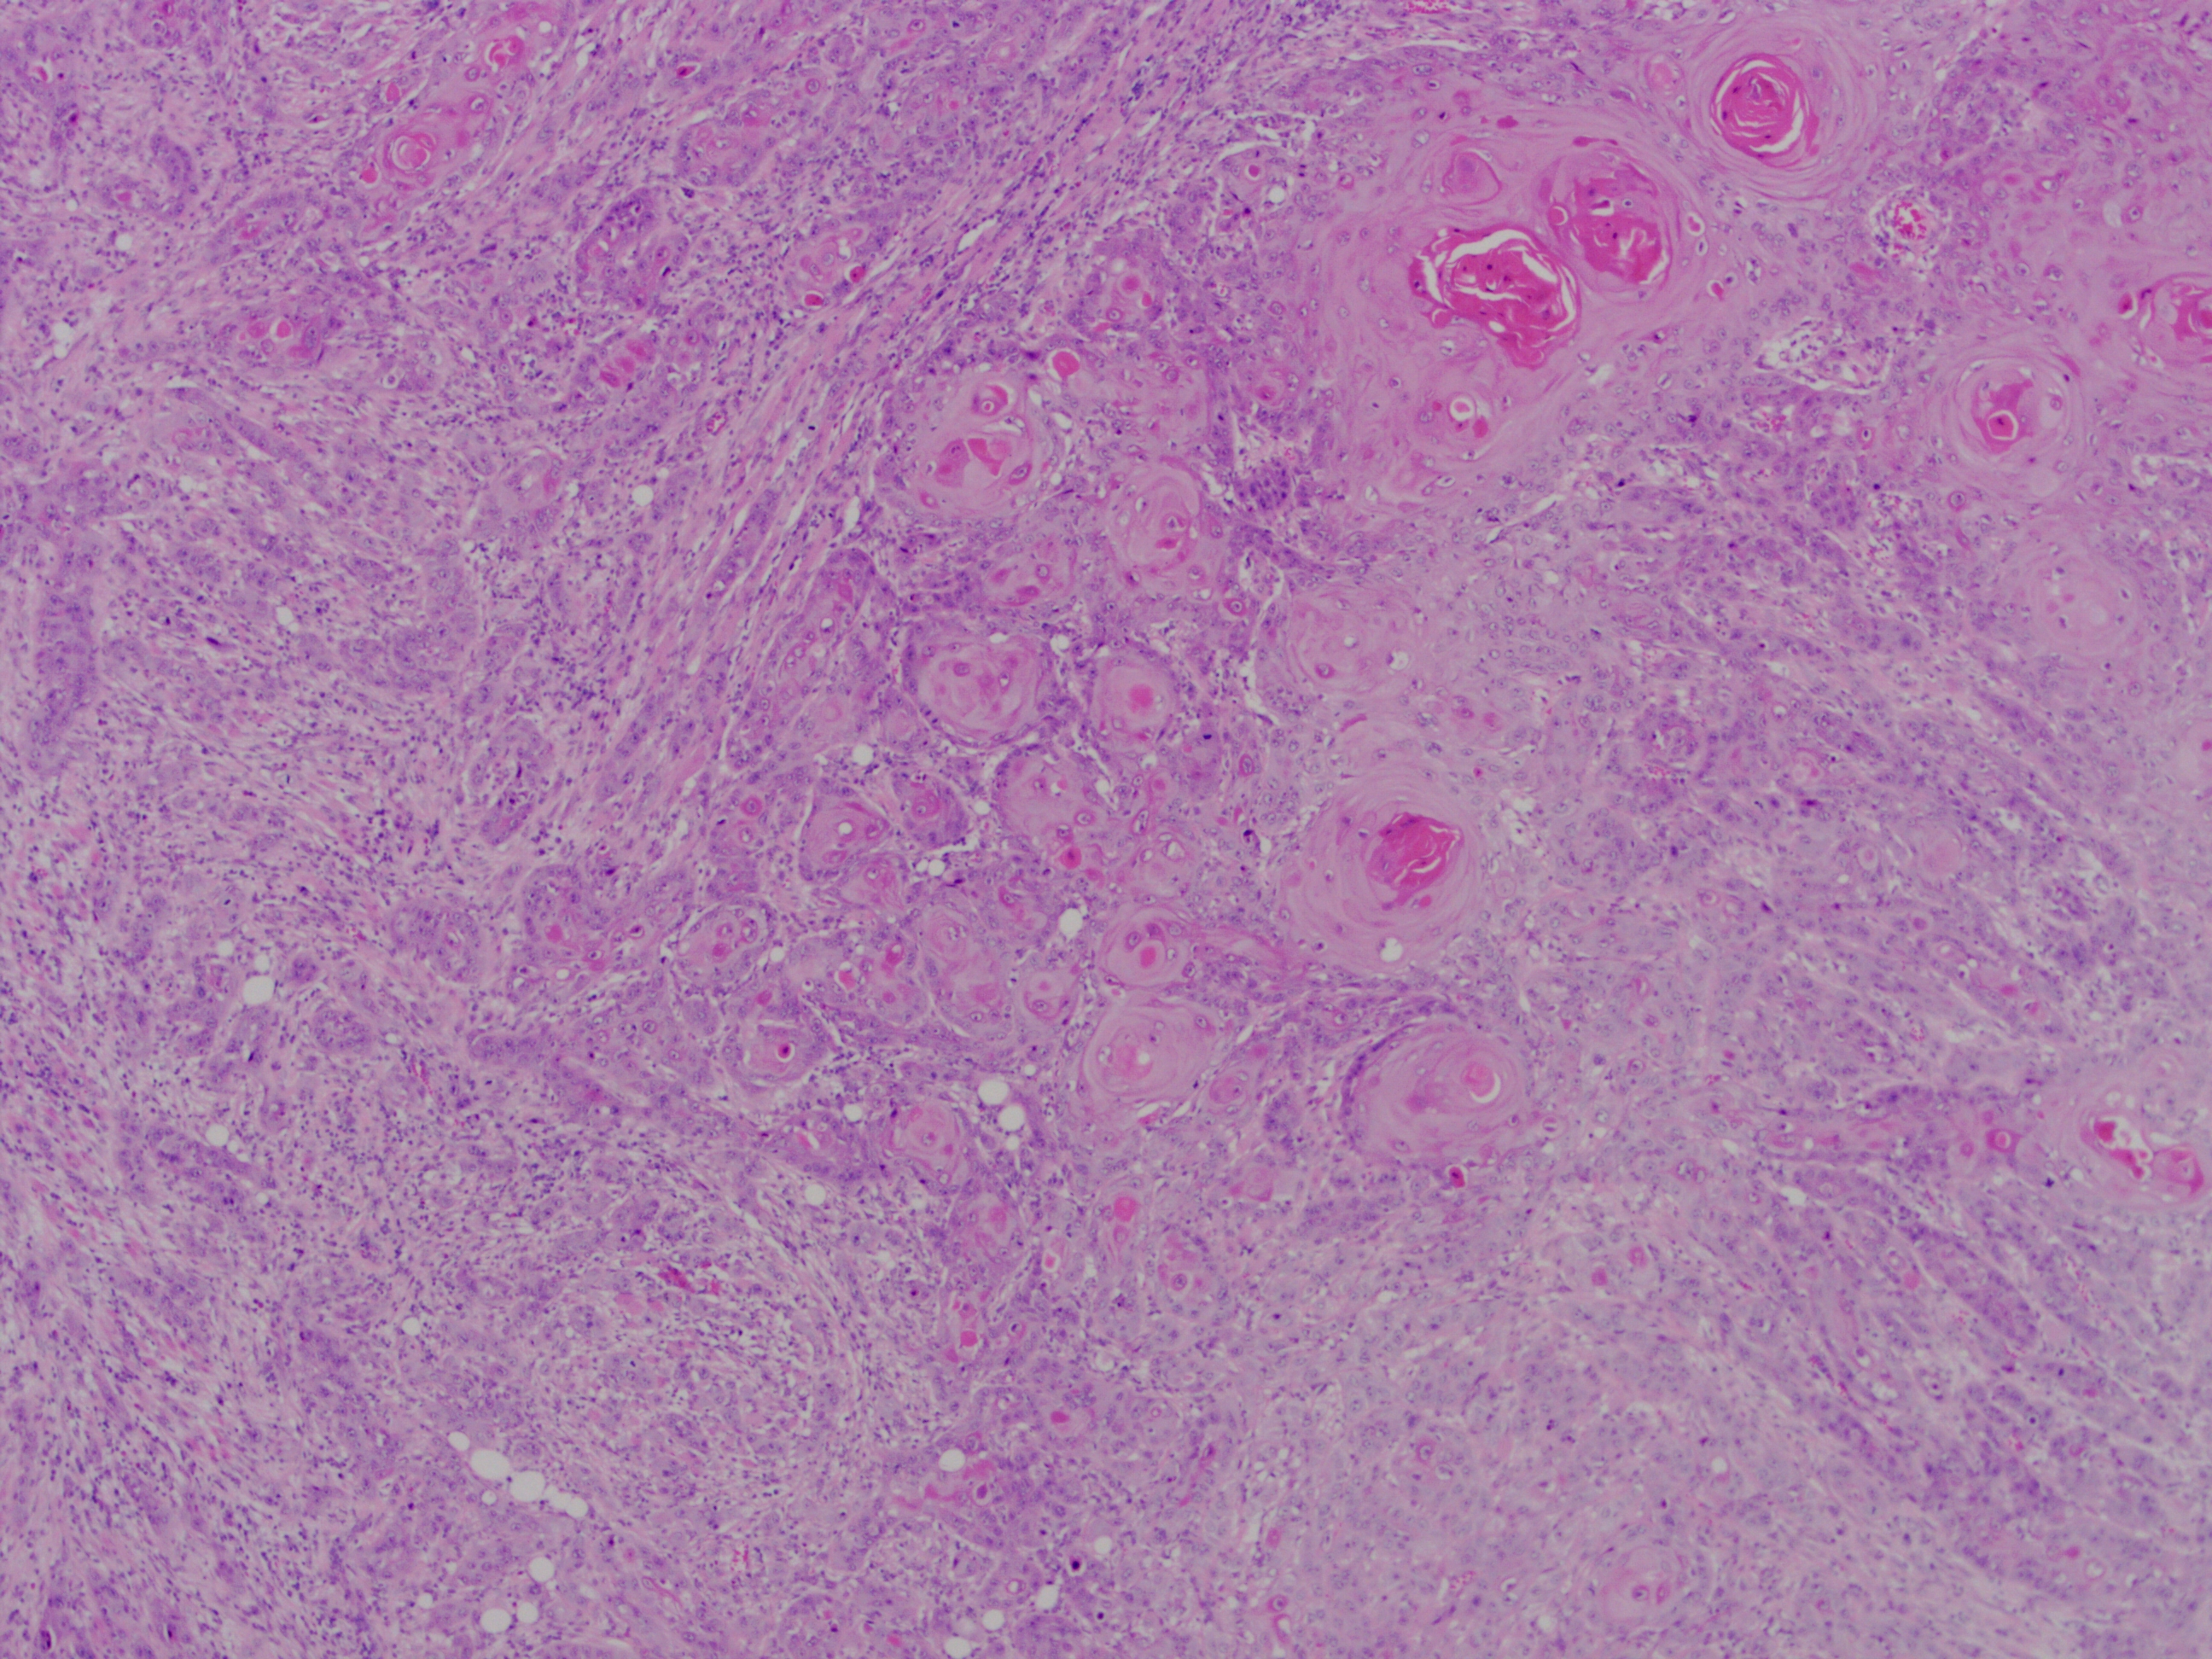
Figure 1. H&E, ×40.
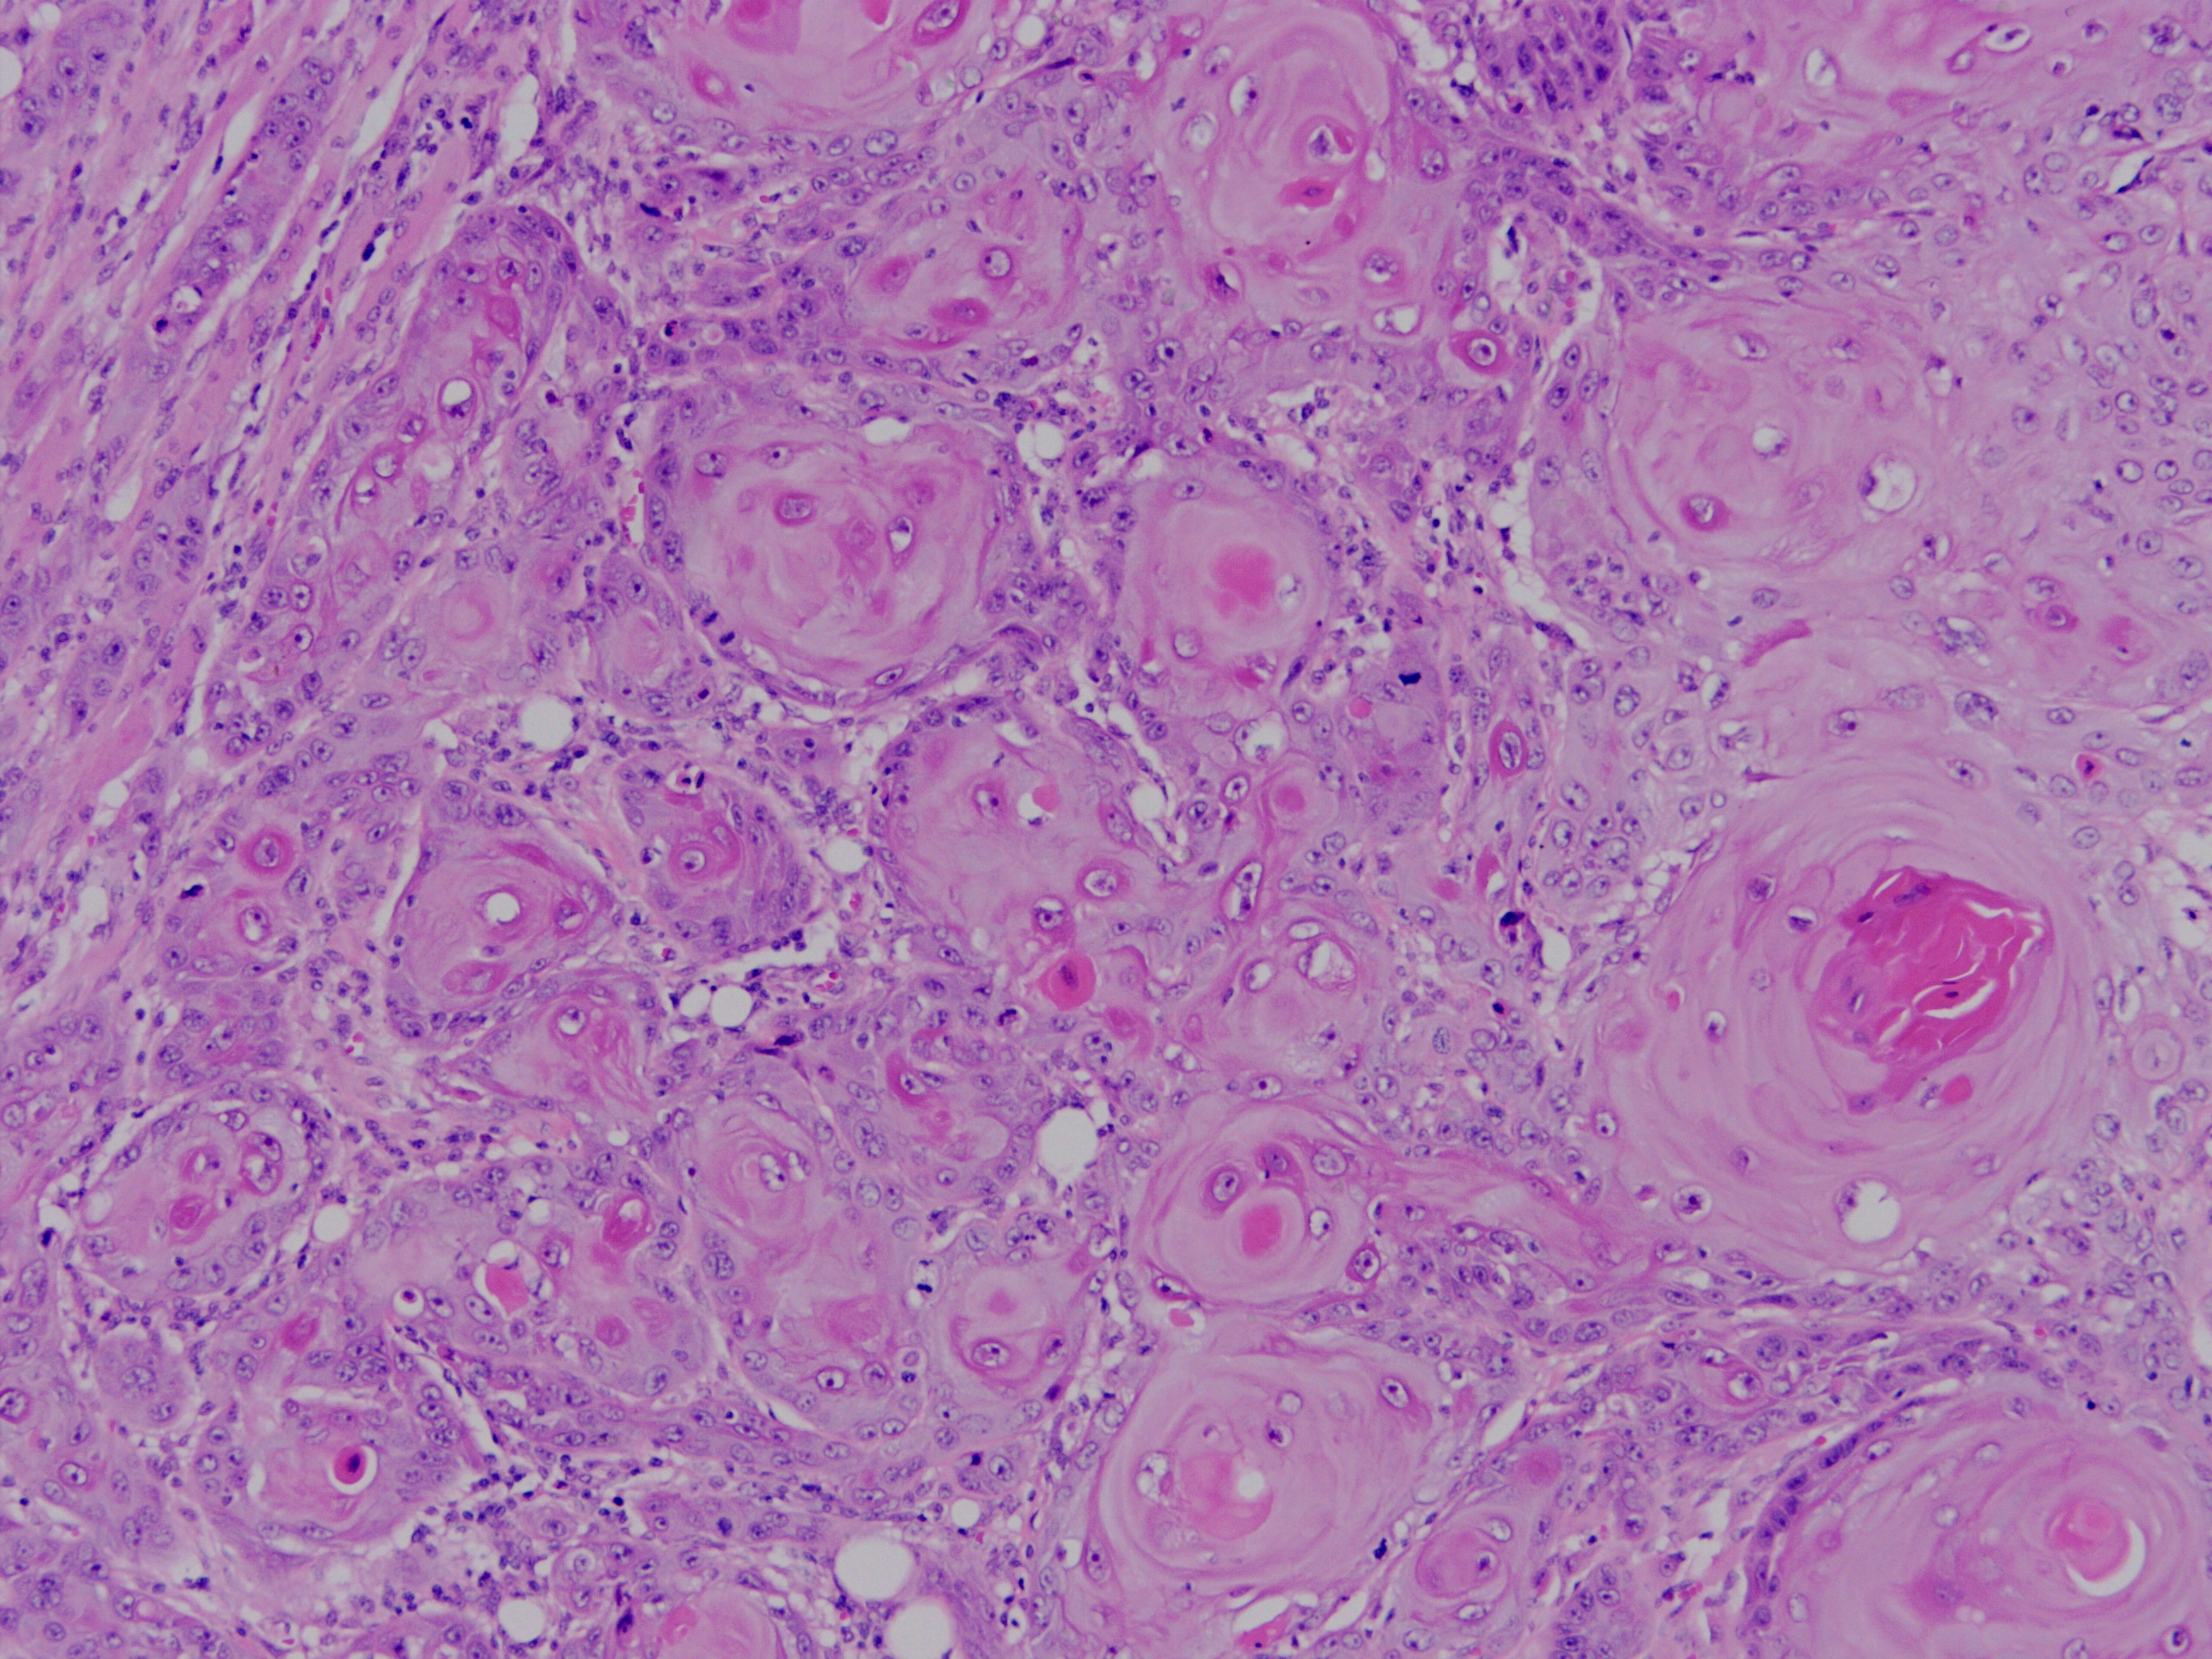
Figure 2. H&E, ×100.
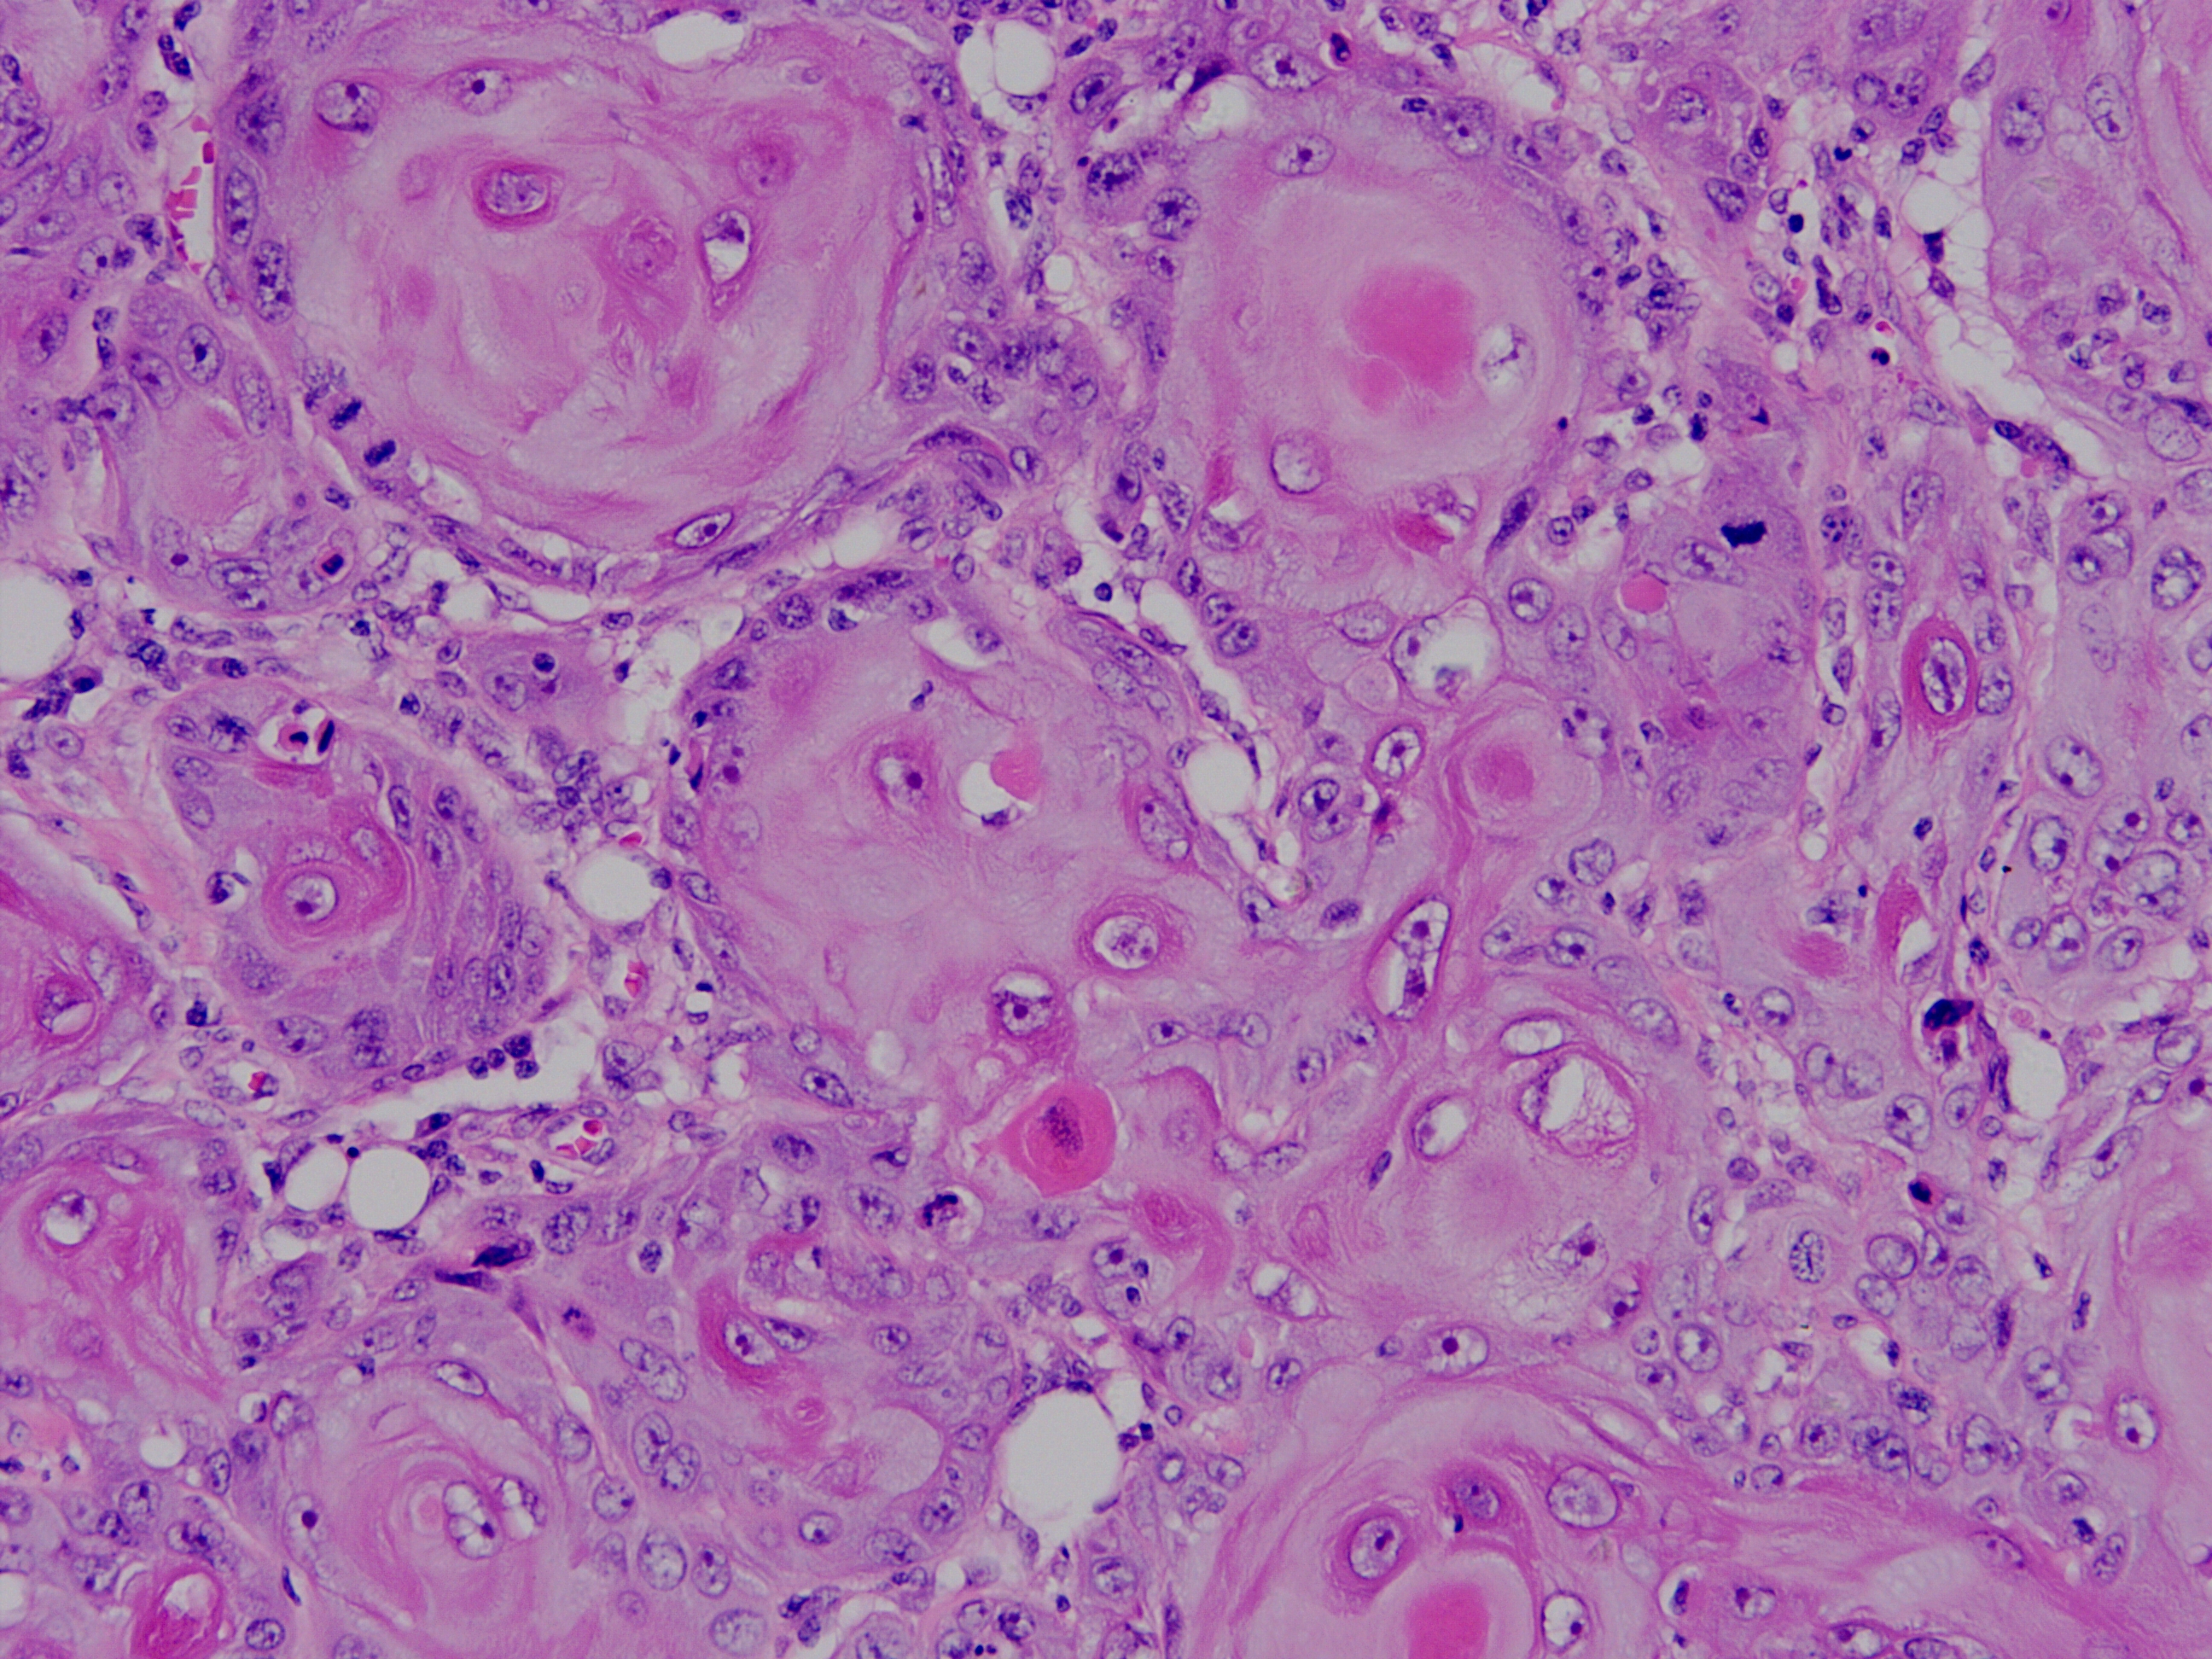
Figure 3. H&E, ×200.
Paraffin section from the tongue, H&E: three views of one area from the core of the tumor.
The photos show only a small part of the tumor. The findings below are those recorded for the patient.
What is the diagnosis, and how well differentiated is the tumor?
Squamous cell carcinoma, moderately differentiated.
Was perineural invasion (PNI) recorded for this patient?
No, none was recorded.
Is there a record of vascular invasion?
No.
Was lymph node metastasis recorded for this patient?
Yes.
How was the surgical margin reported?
Negative.